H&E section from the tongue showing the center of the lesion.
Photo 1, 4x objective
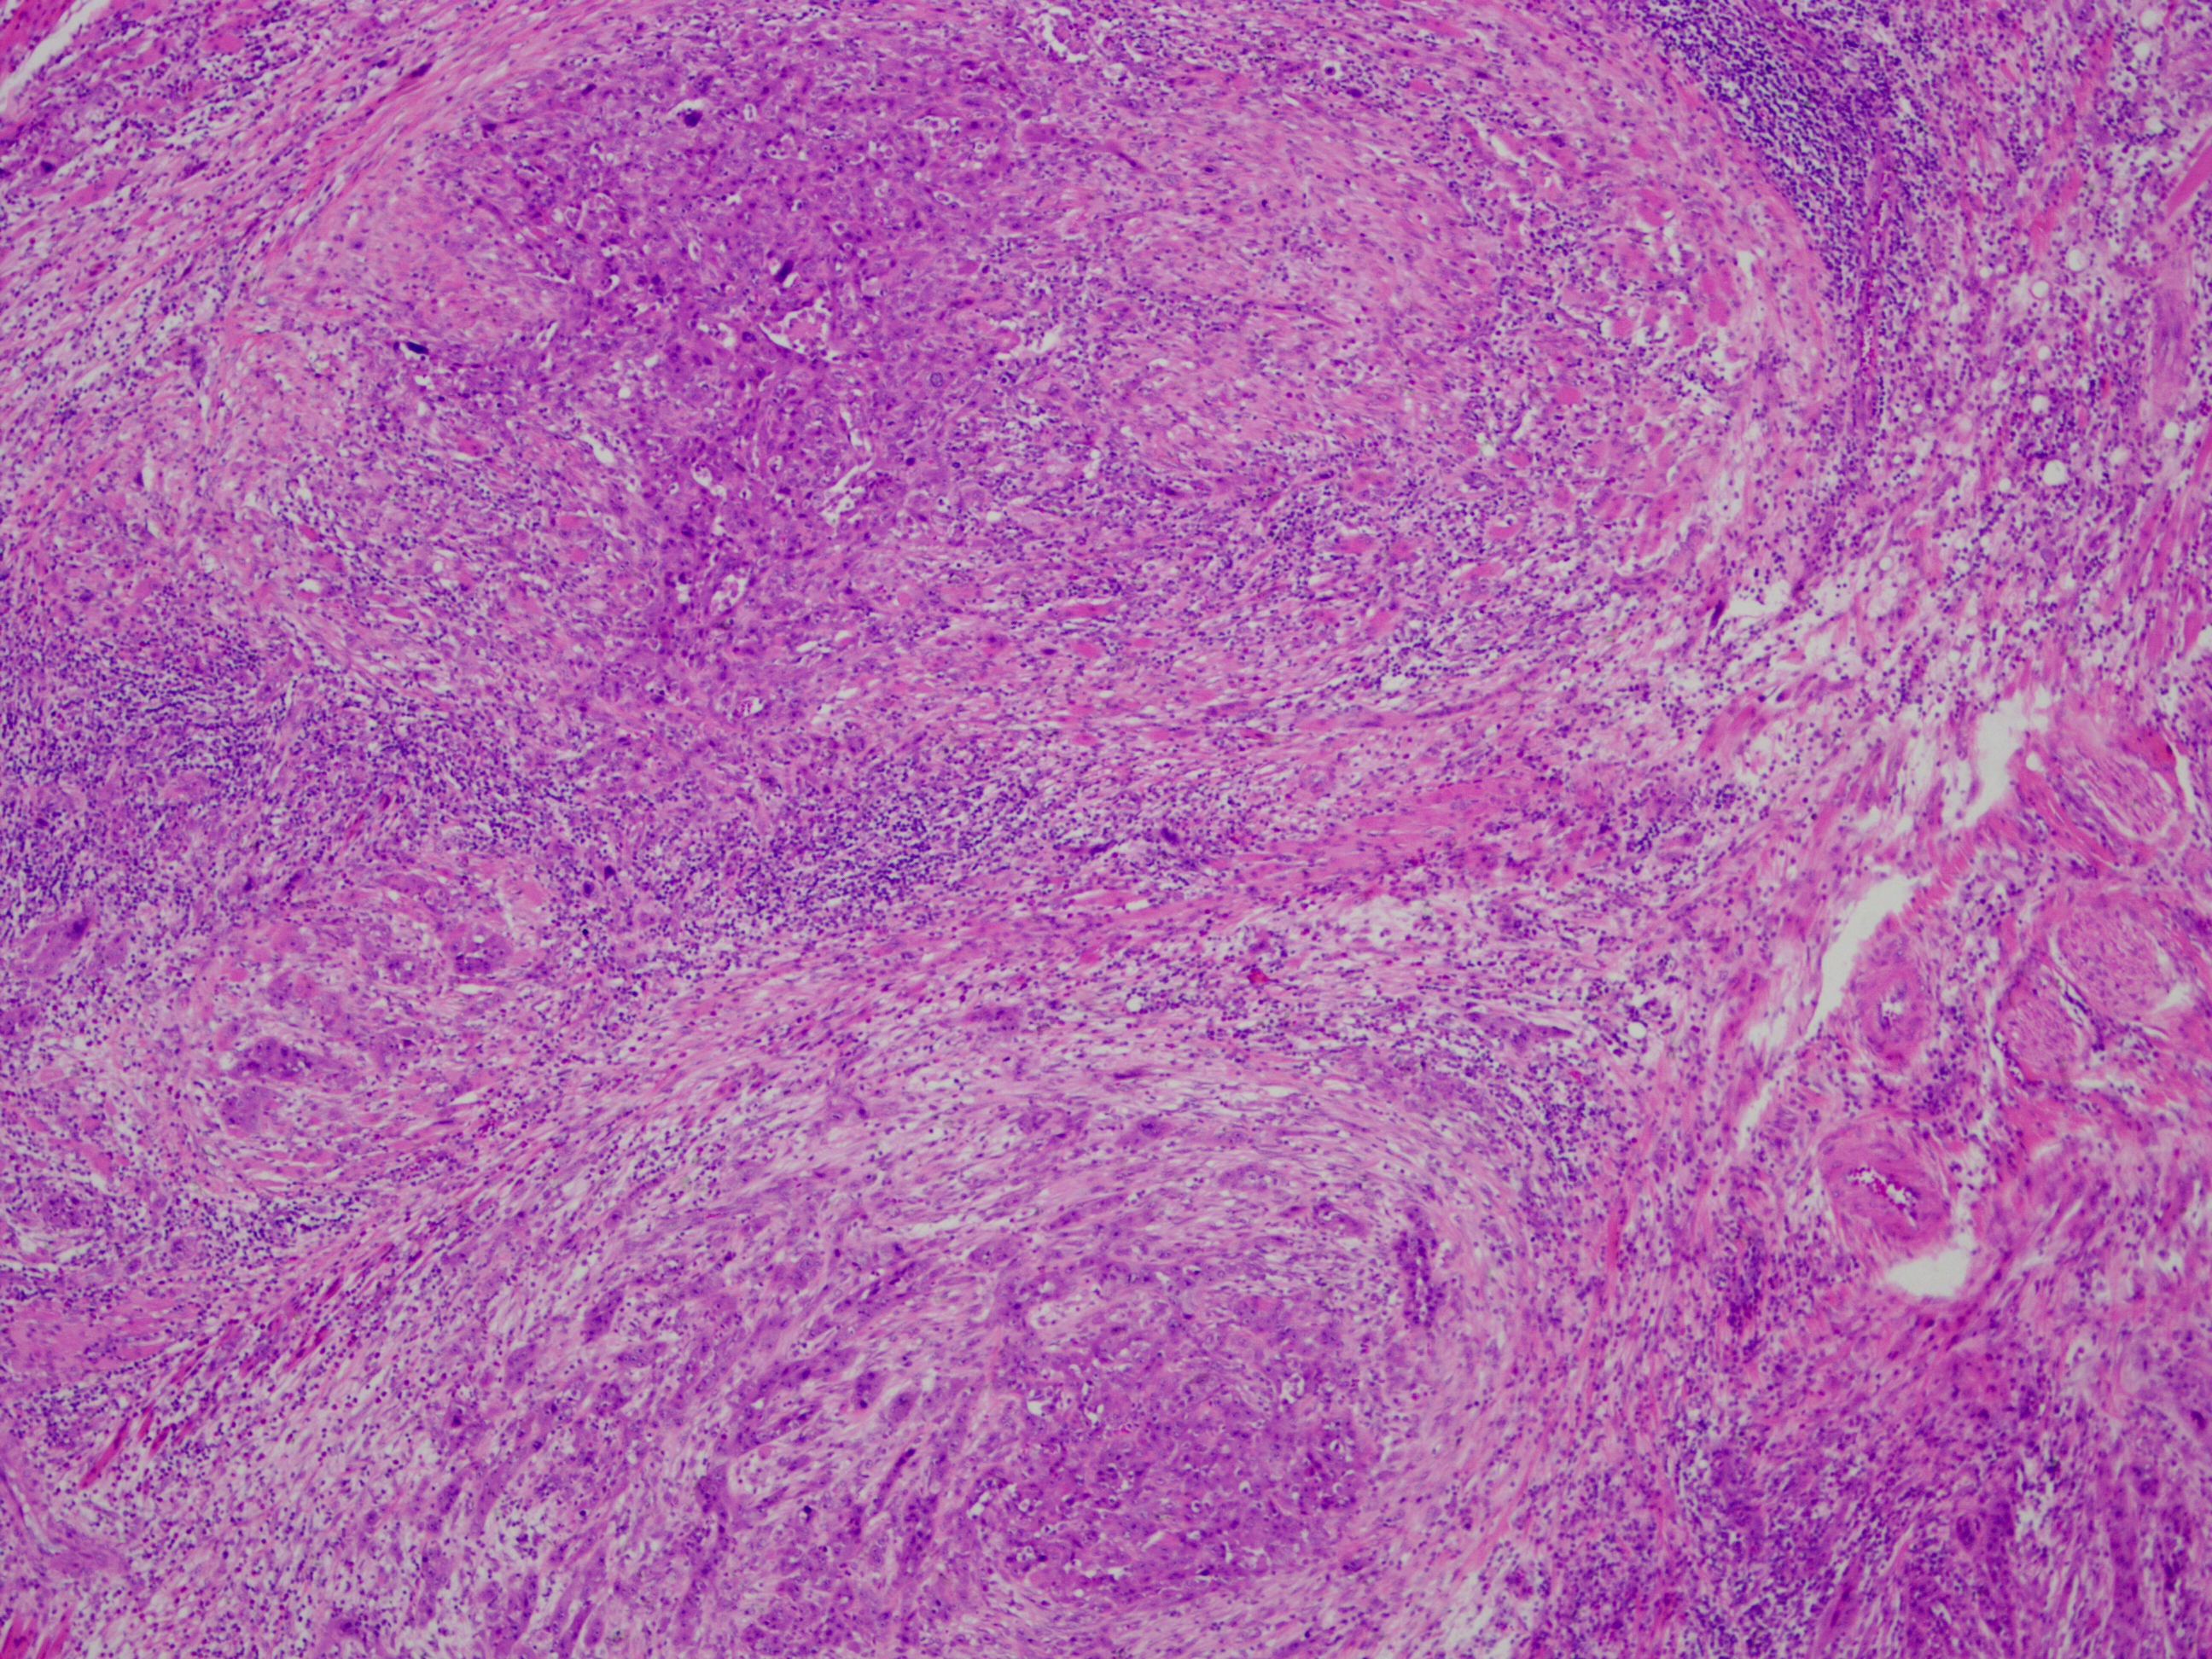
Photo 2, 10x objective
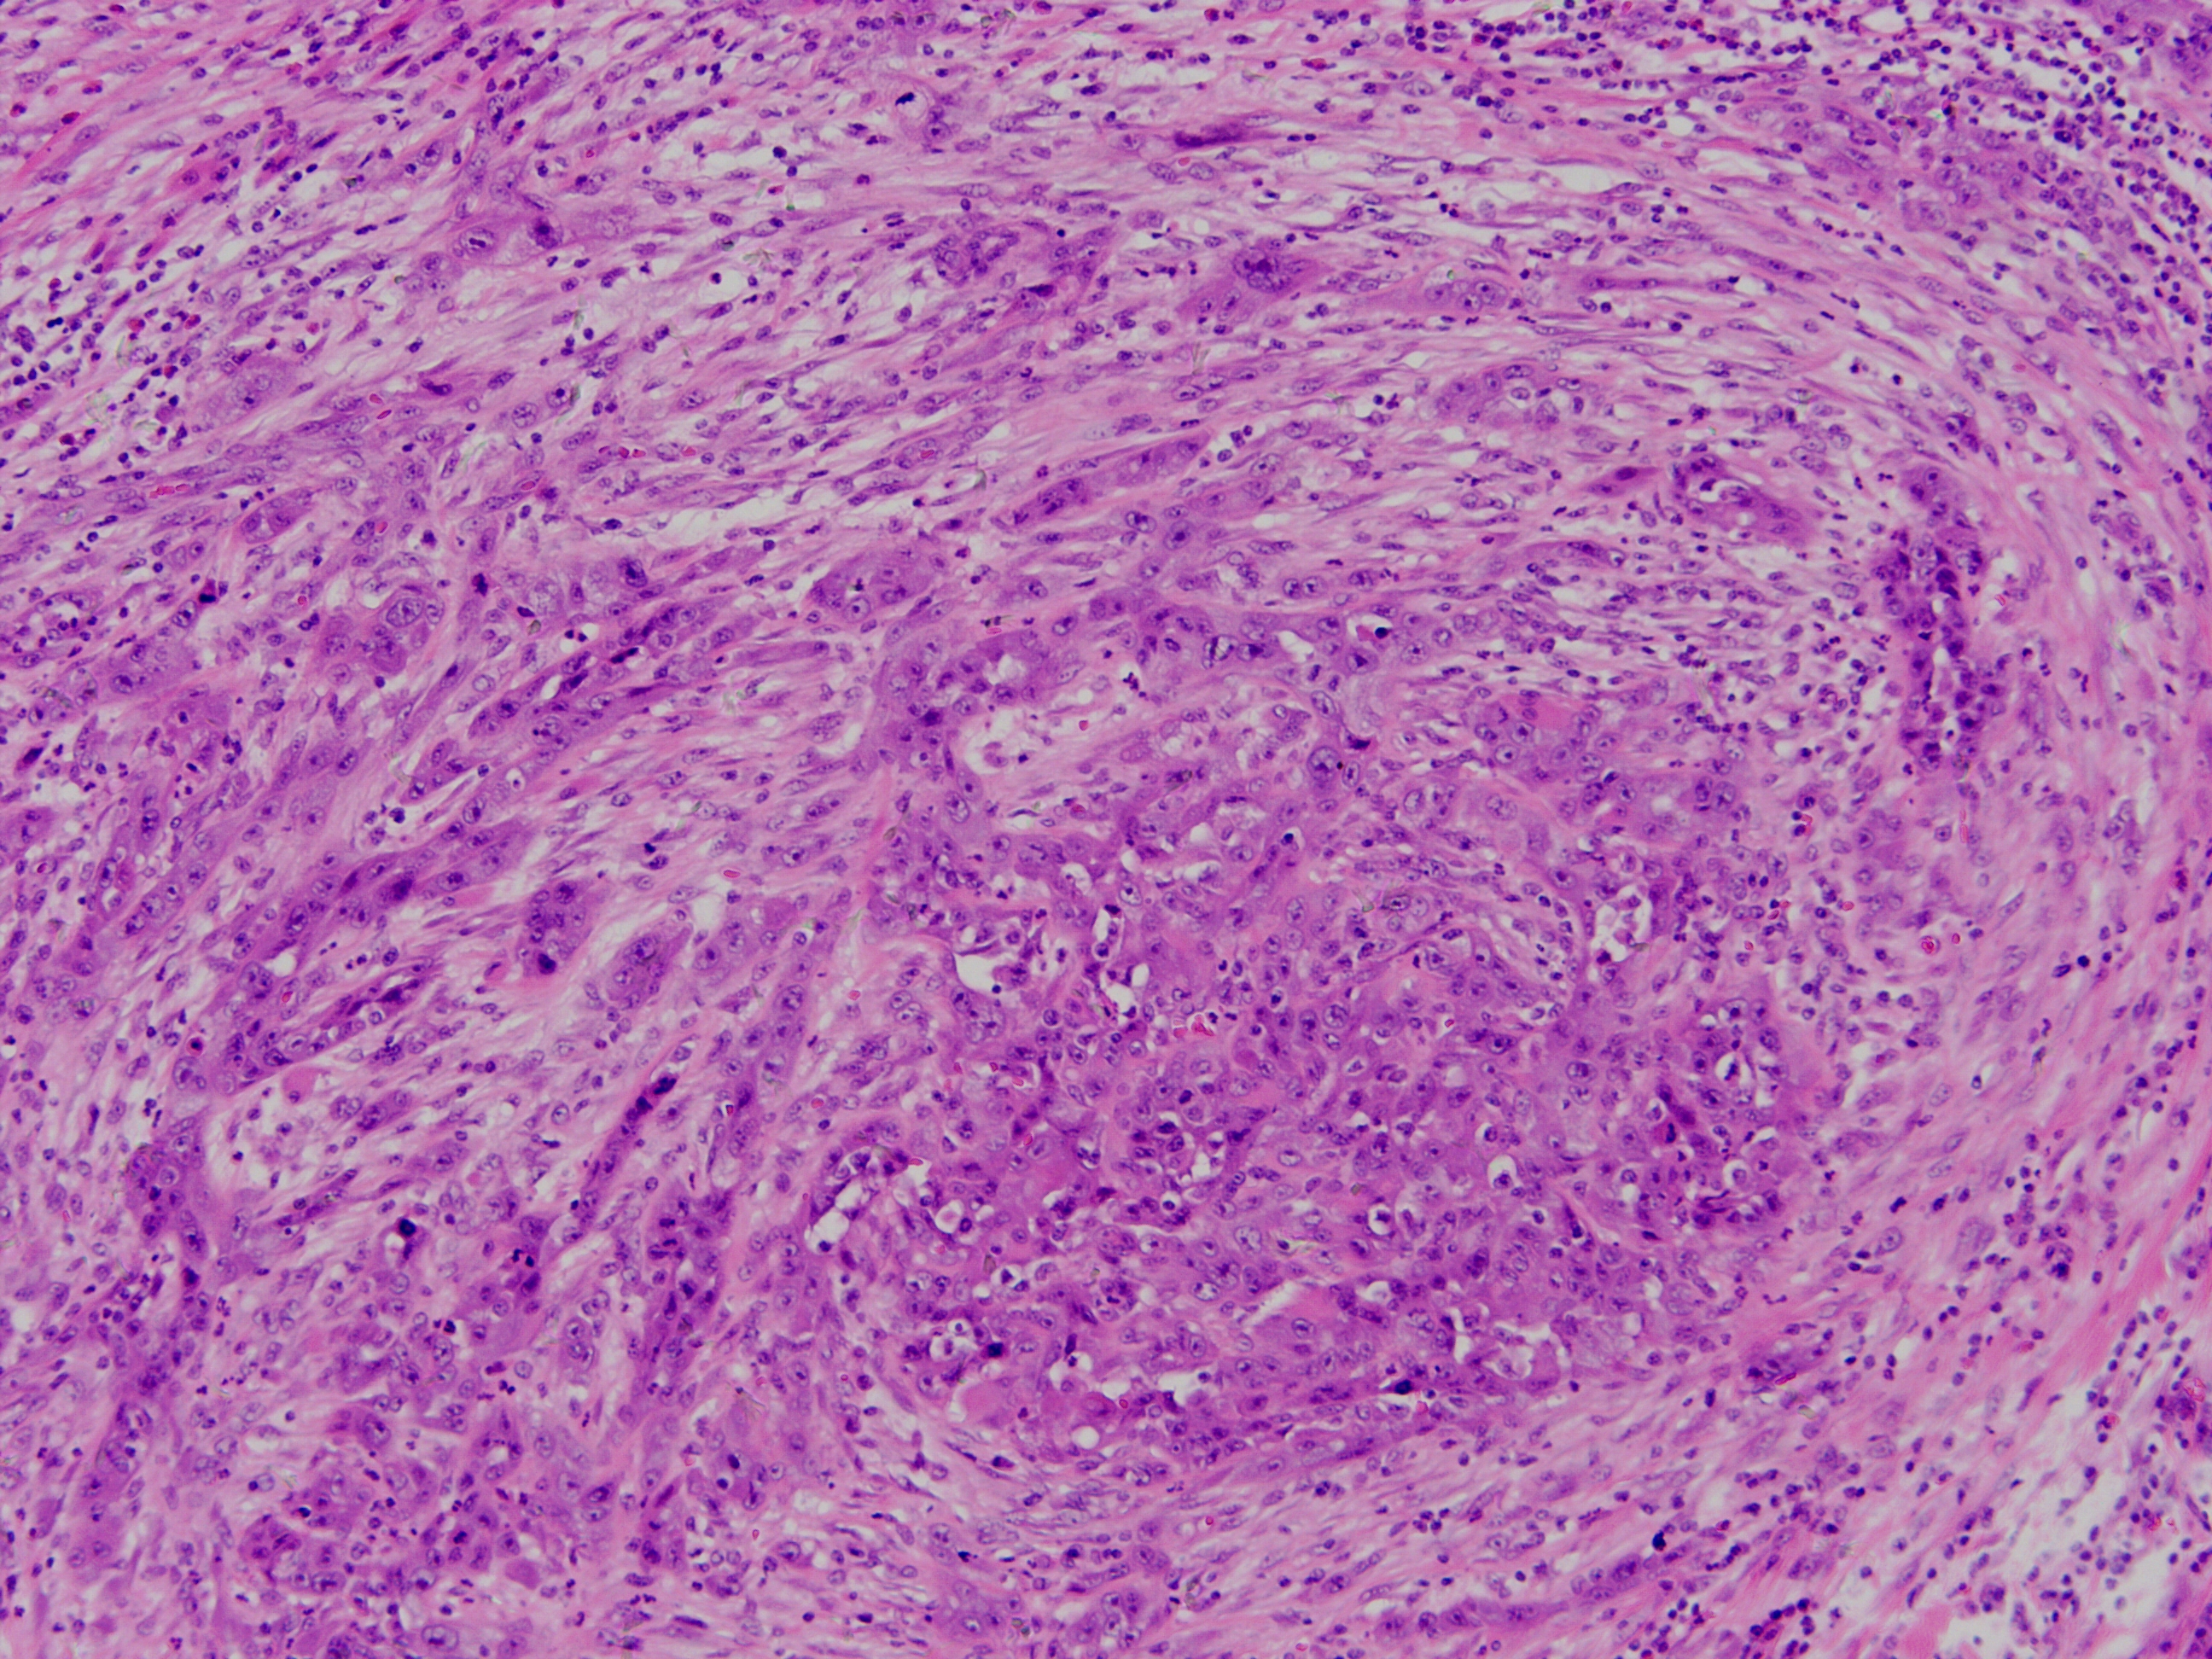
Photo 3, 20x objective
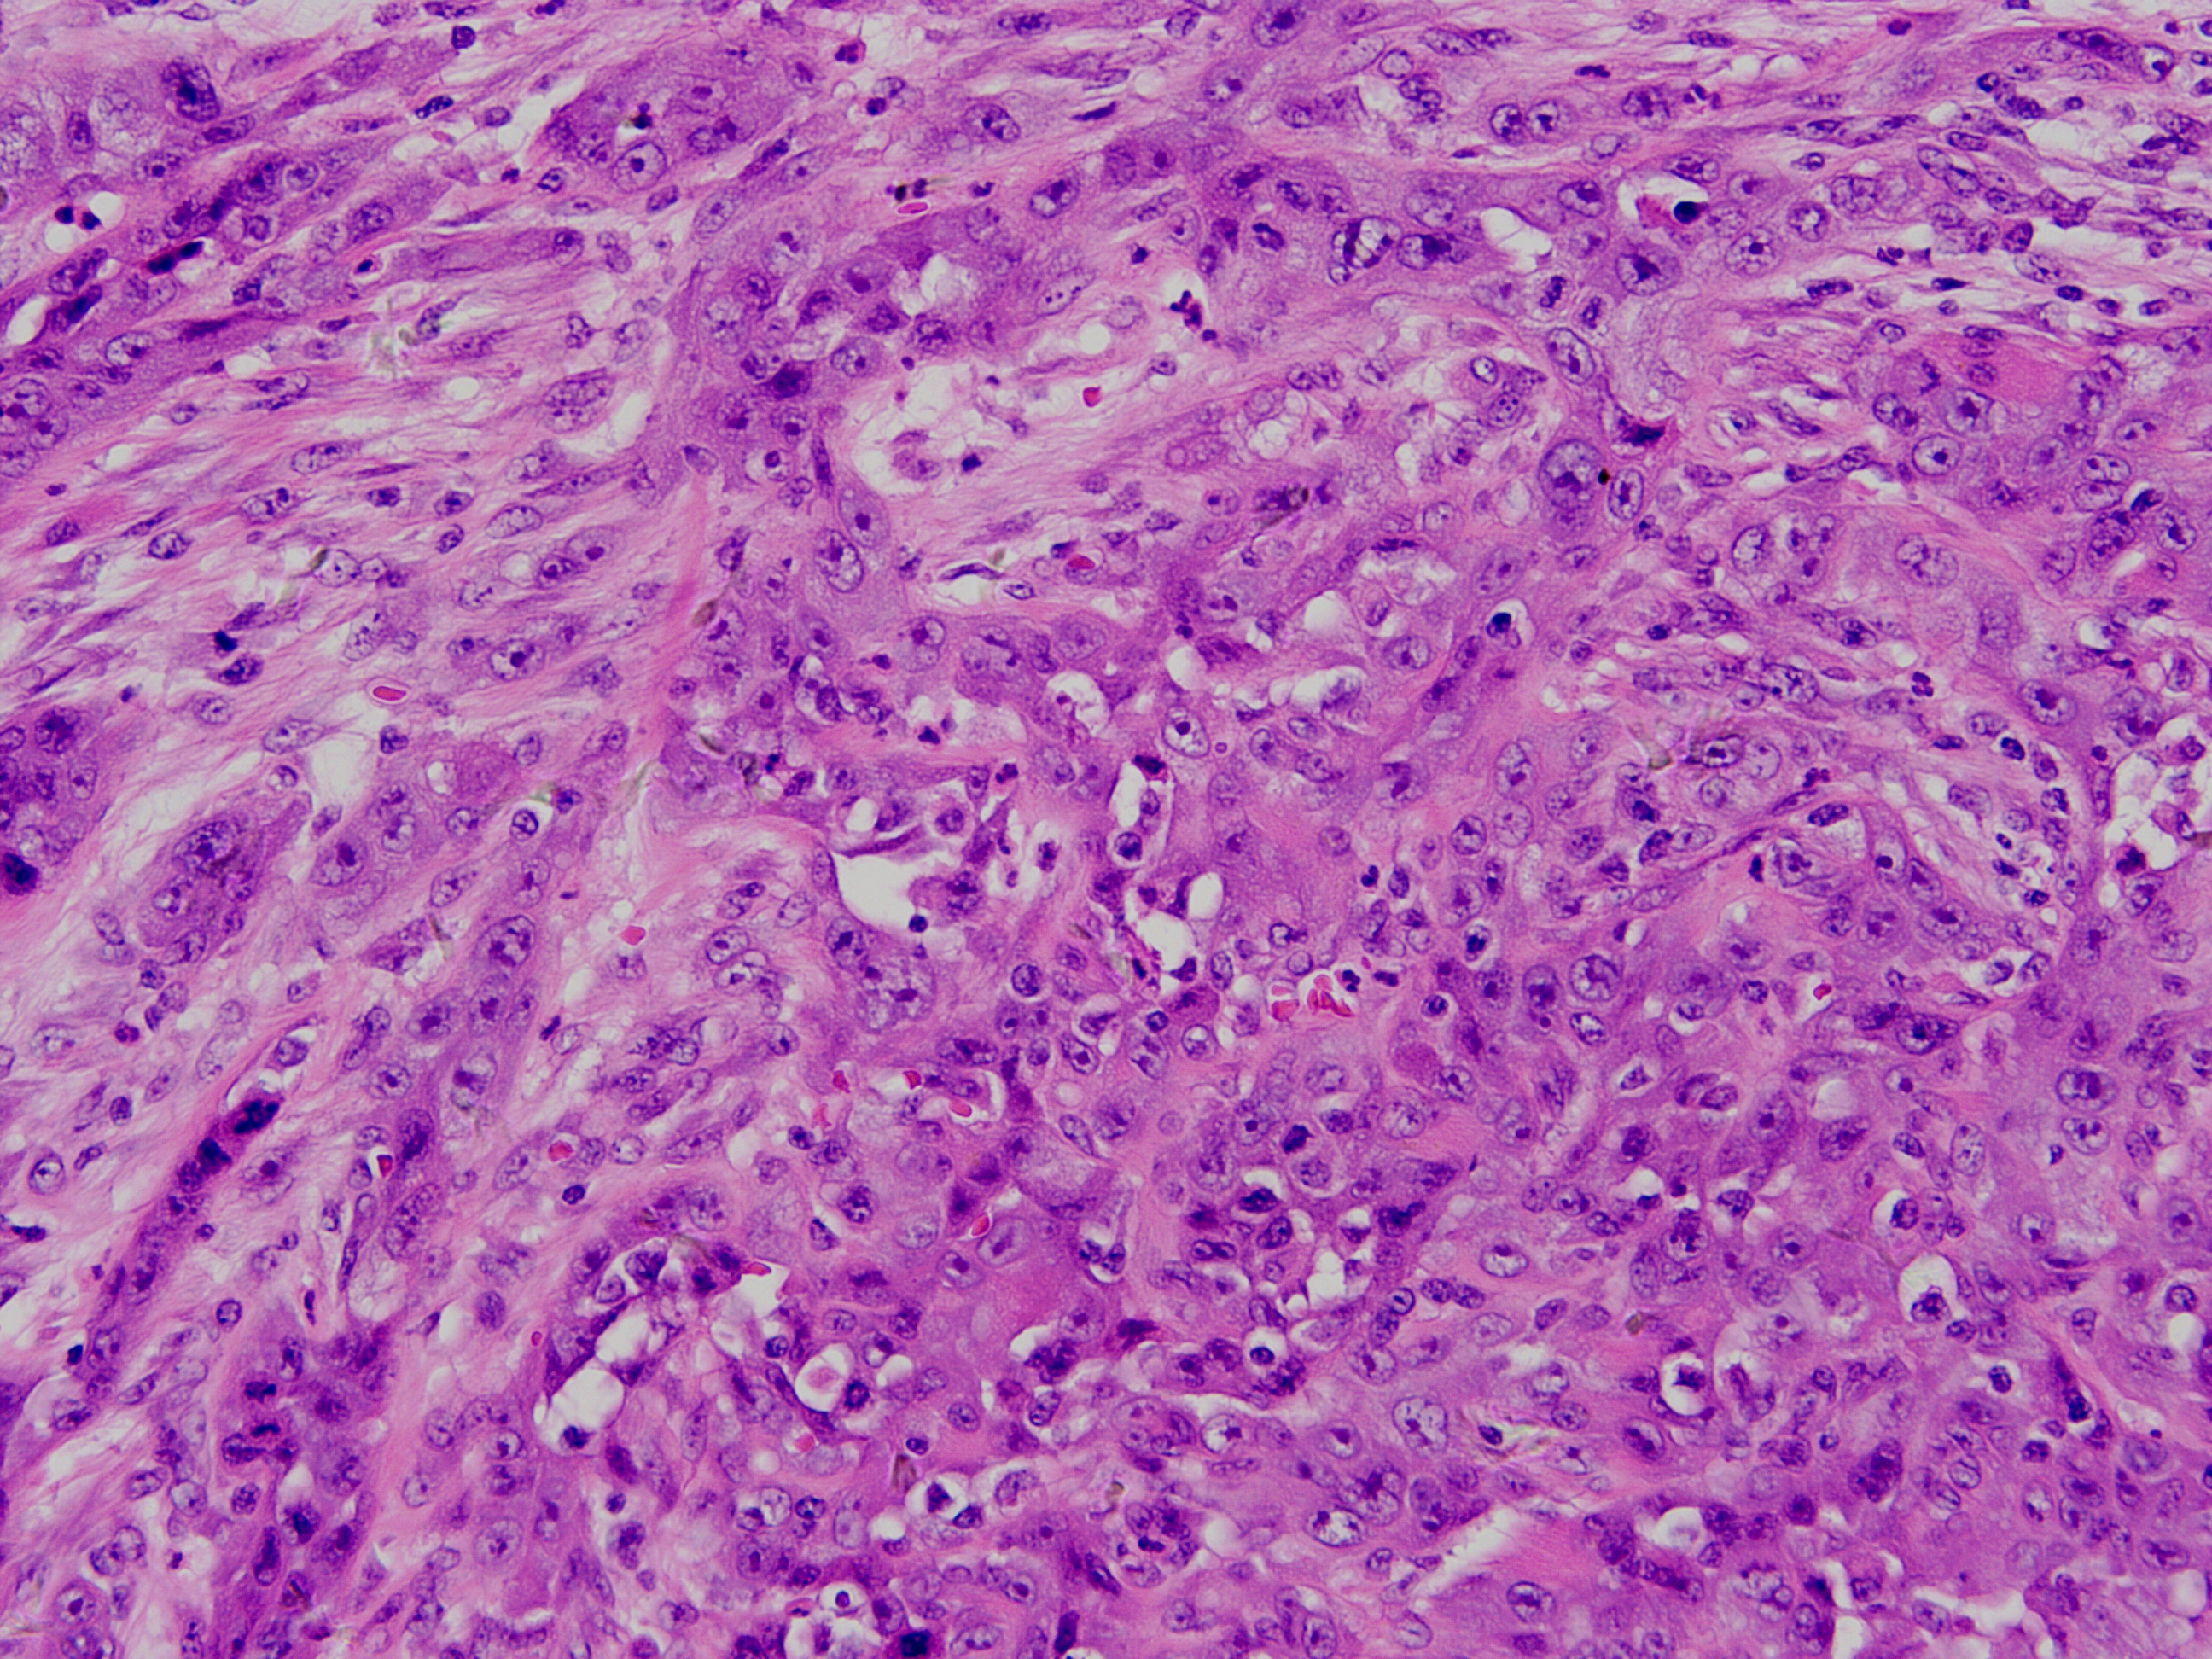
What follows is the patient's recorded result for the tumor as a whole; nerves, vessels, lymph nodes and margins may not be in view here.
The recorded diagnosis is squamous cell carcinoma, poorly differentiated. There is no record of vascular invasion, perineural invasion or regional lymph node metastasis. The surgical margin was clear of tumor.